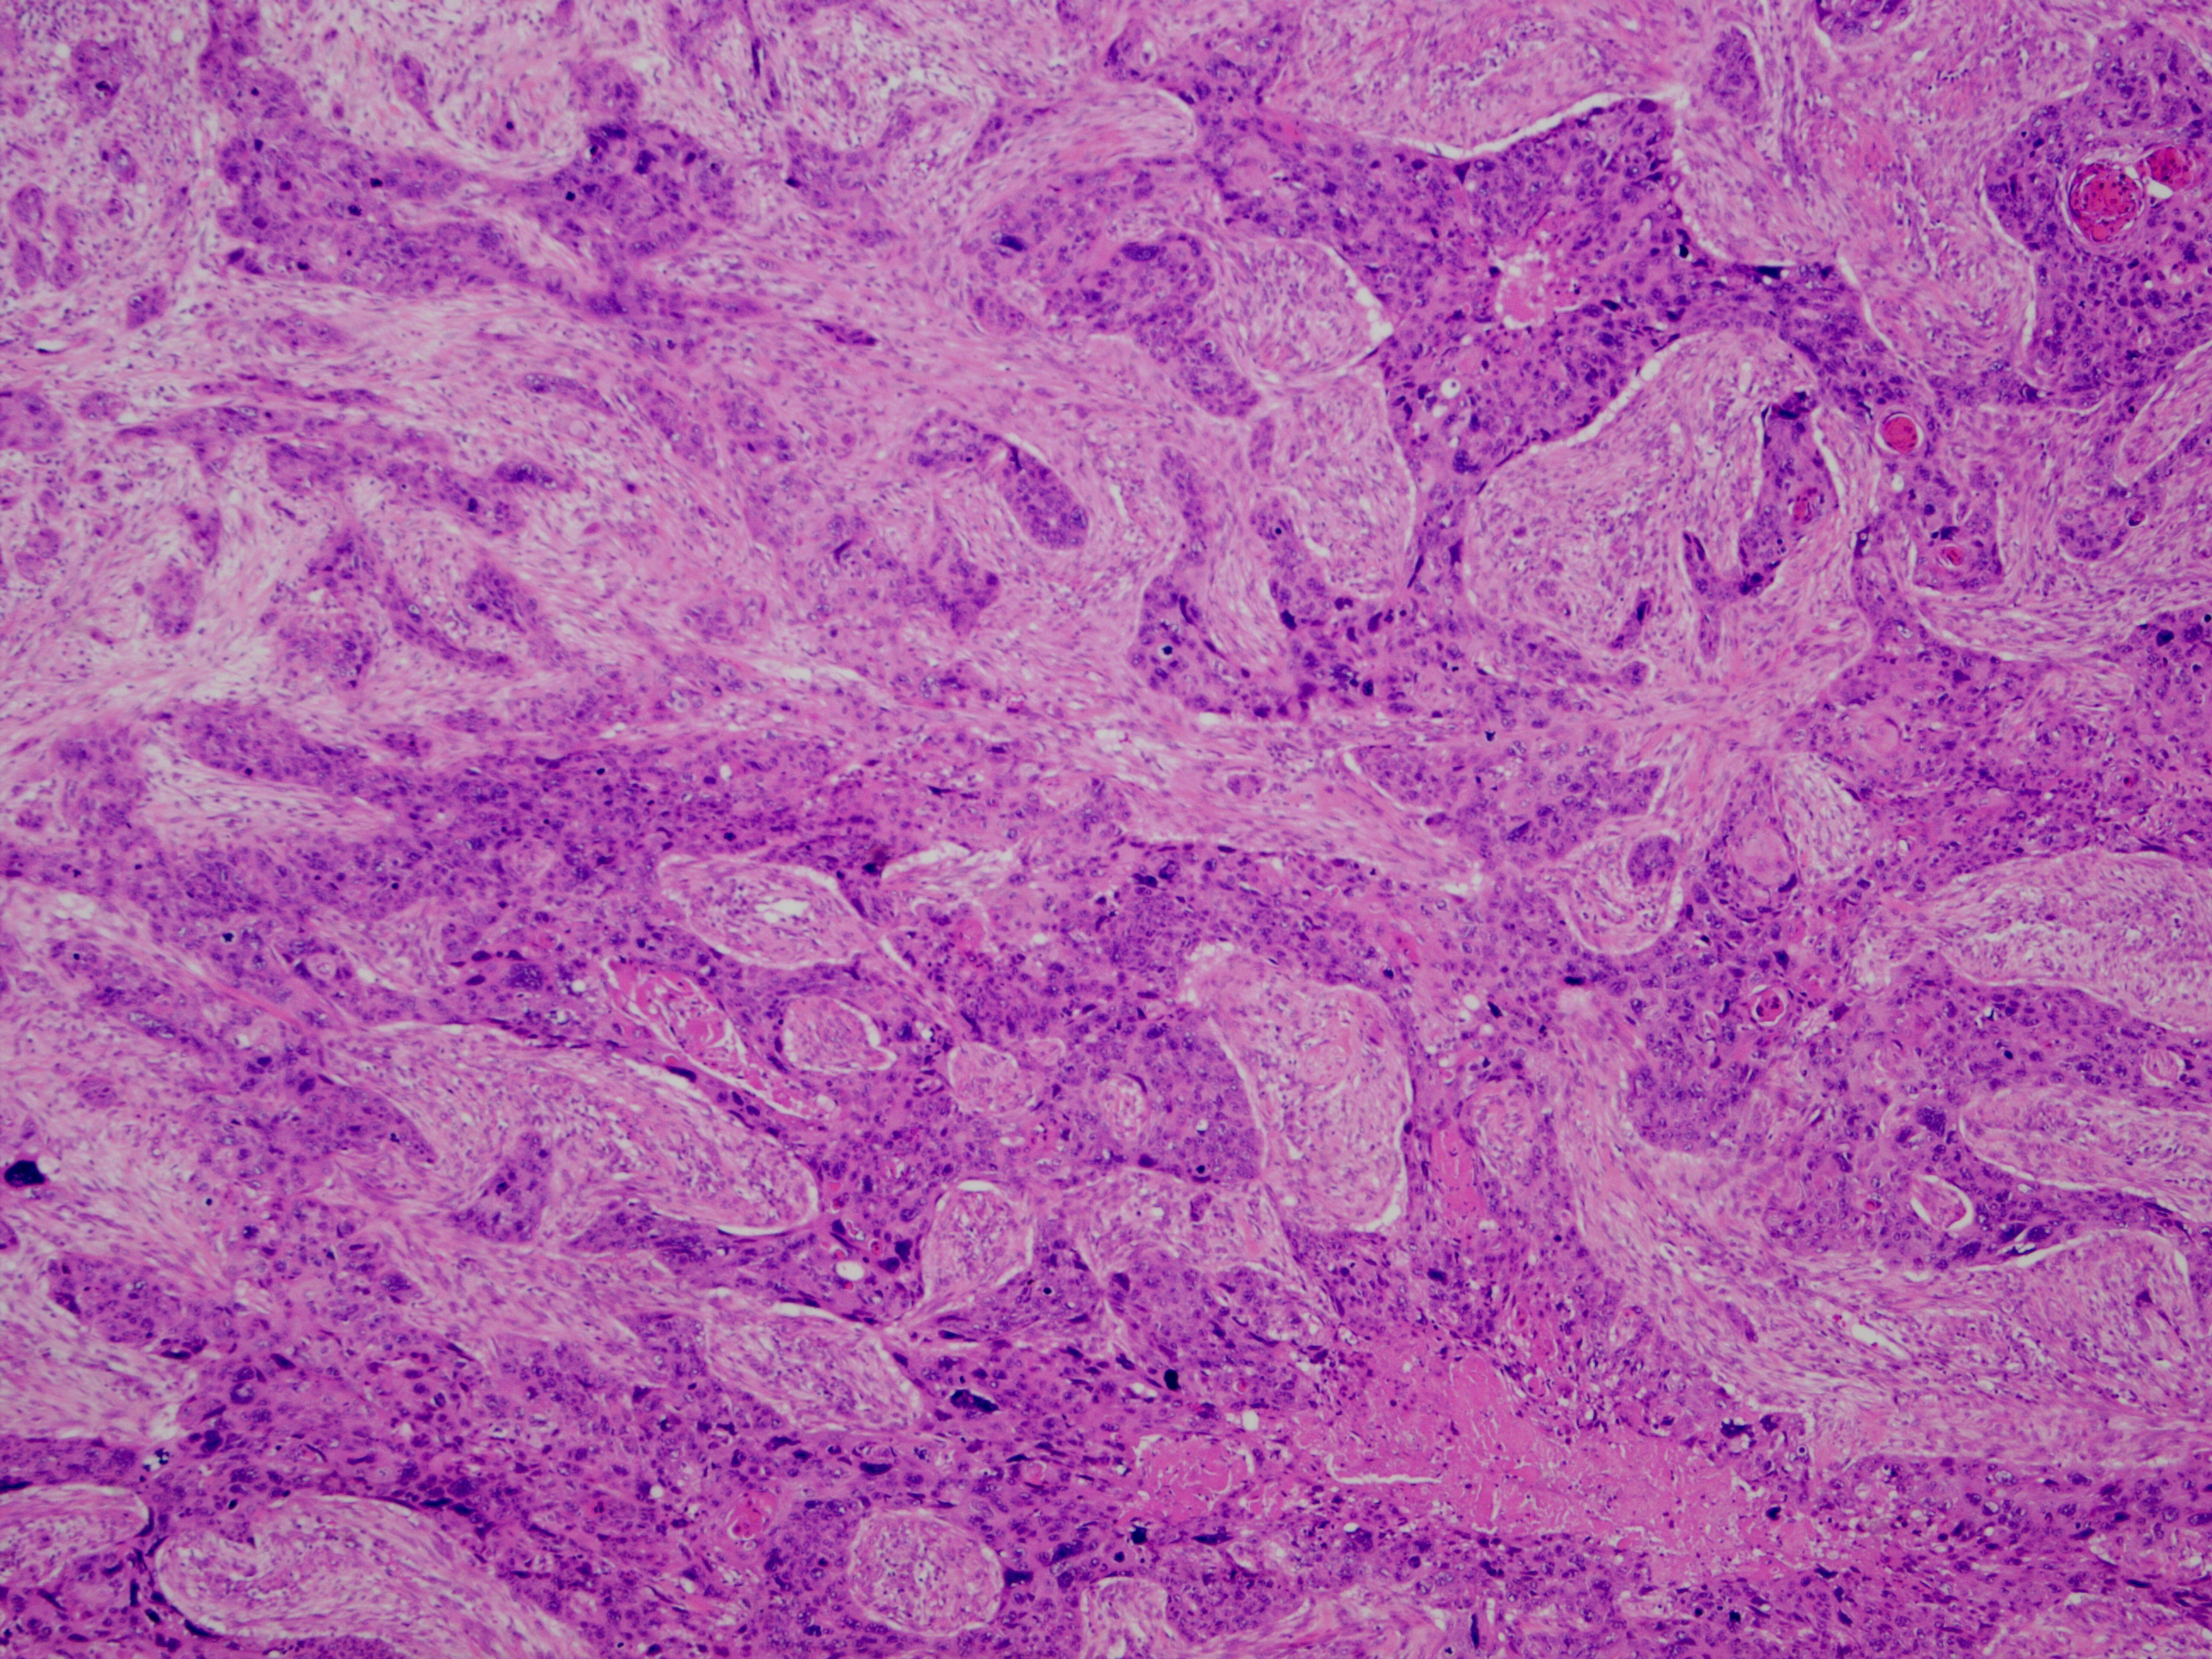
(H&E, 4× objective)
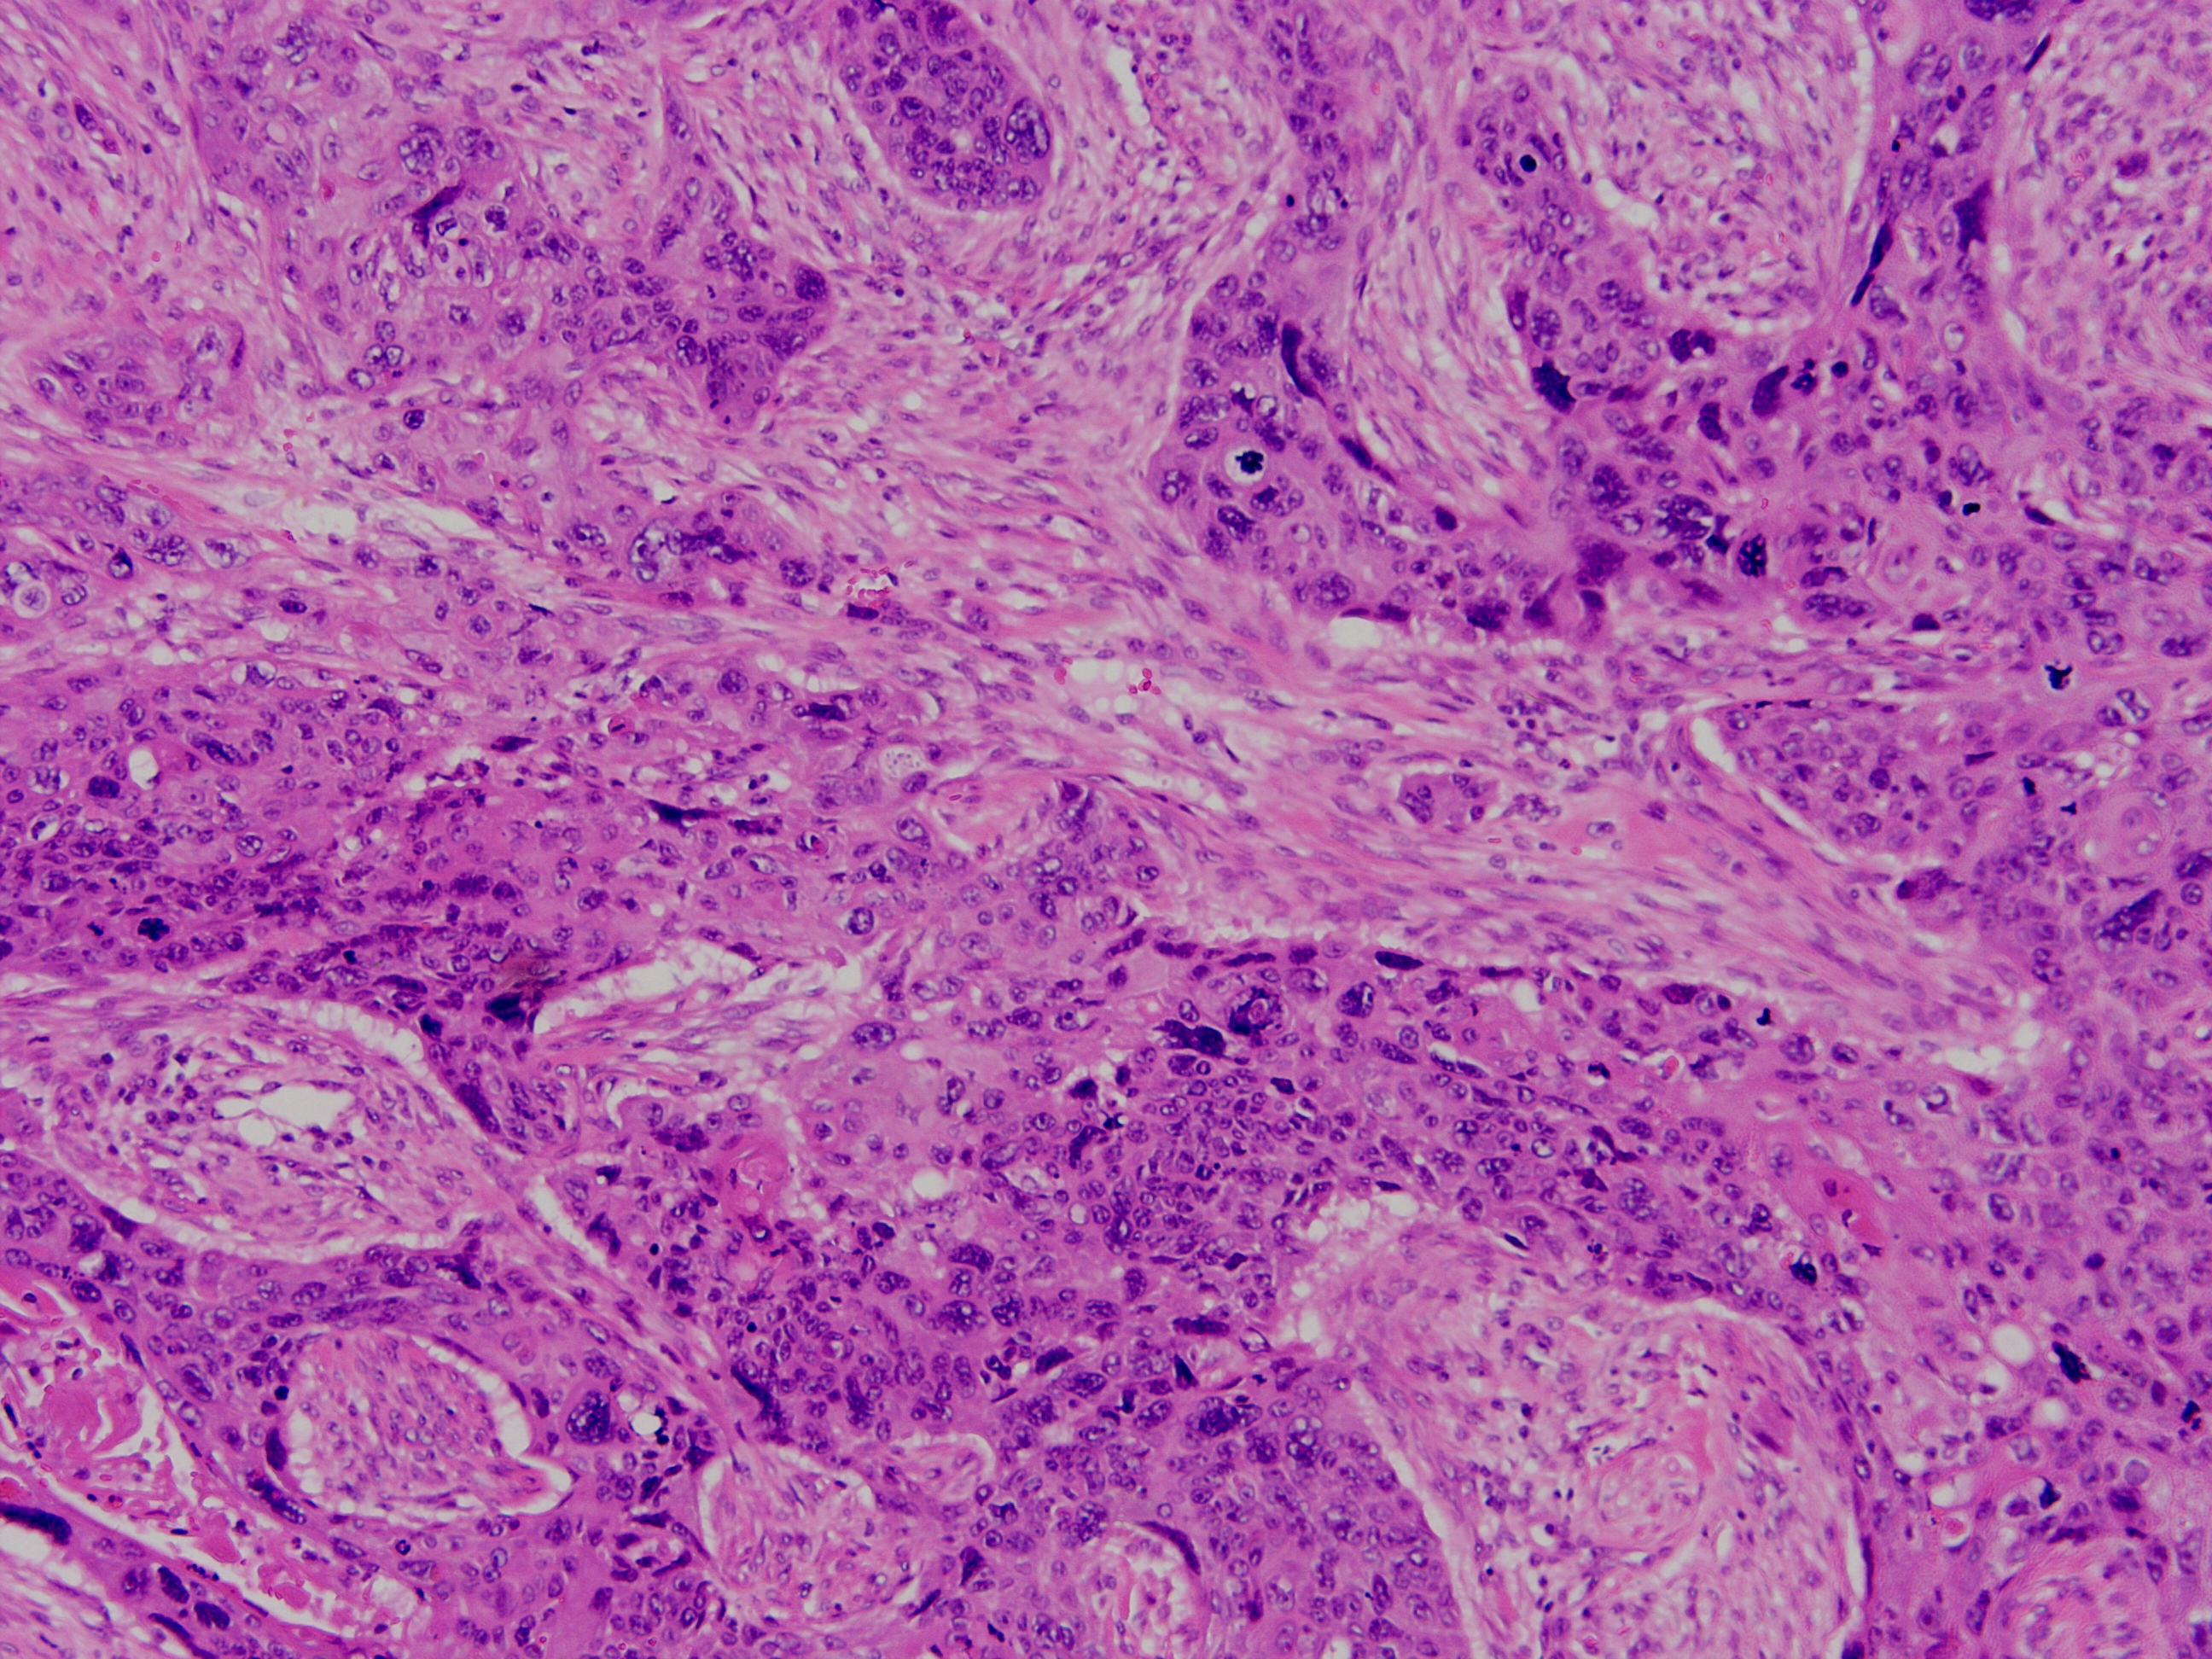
(H&E, 10× objective)
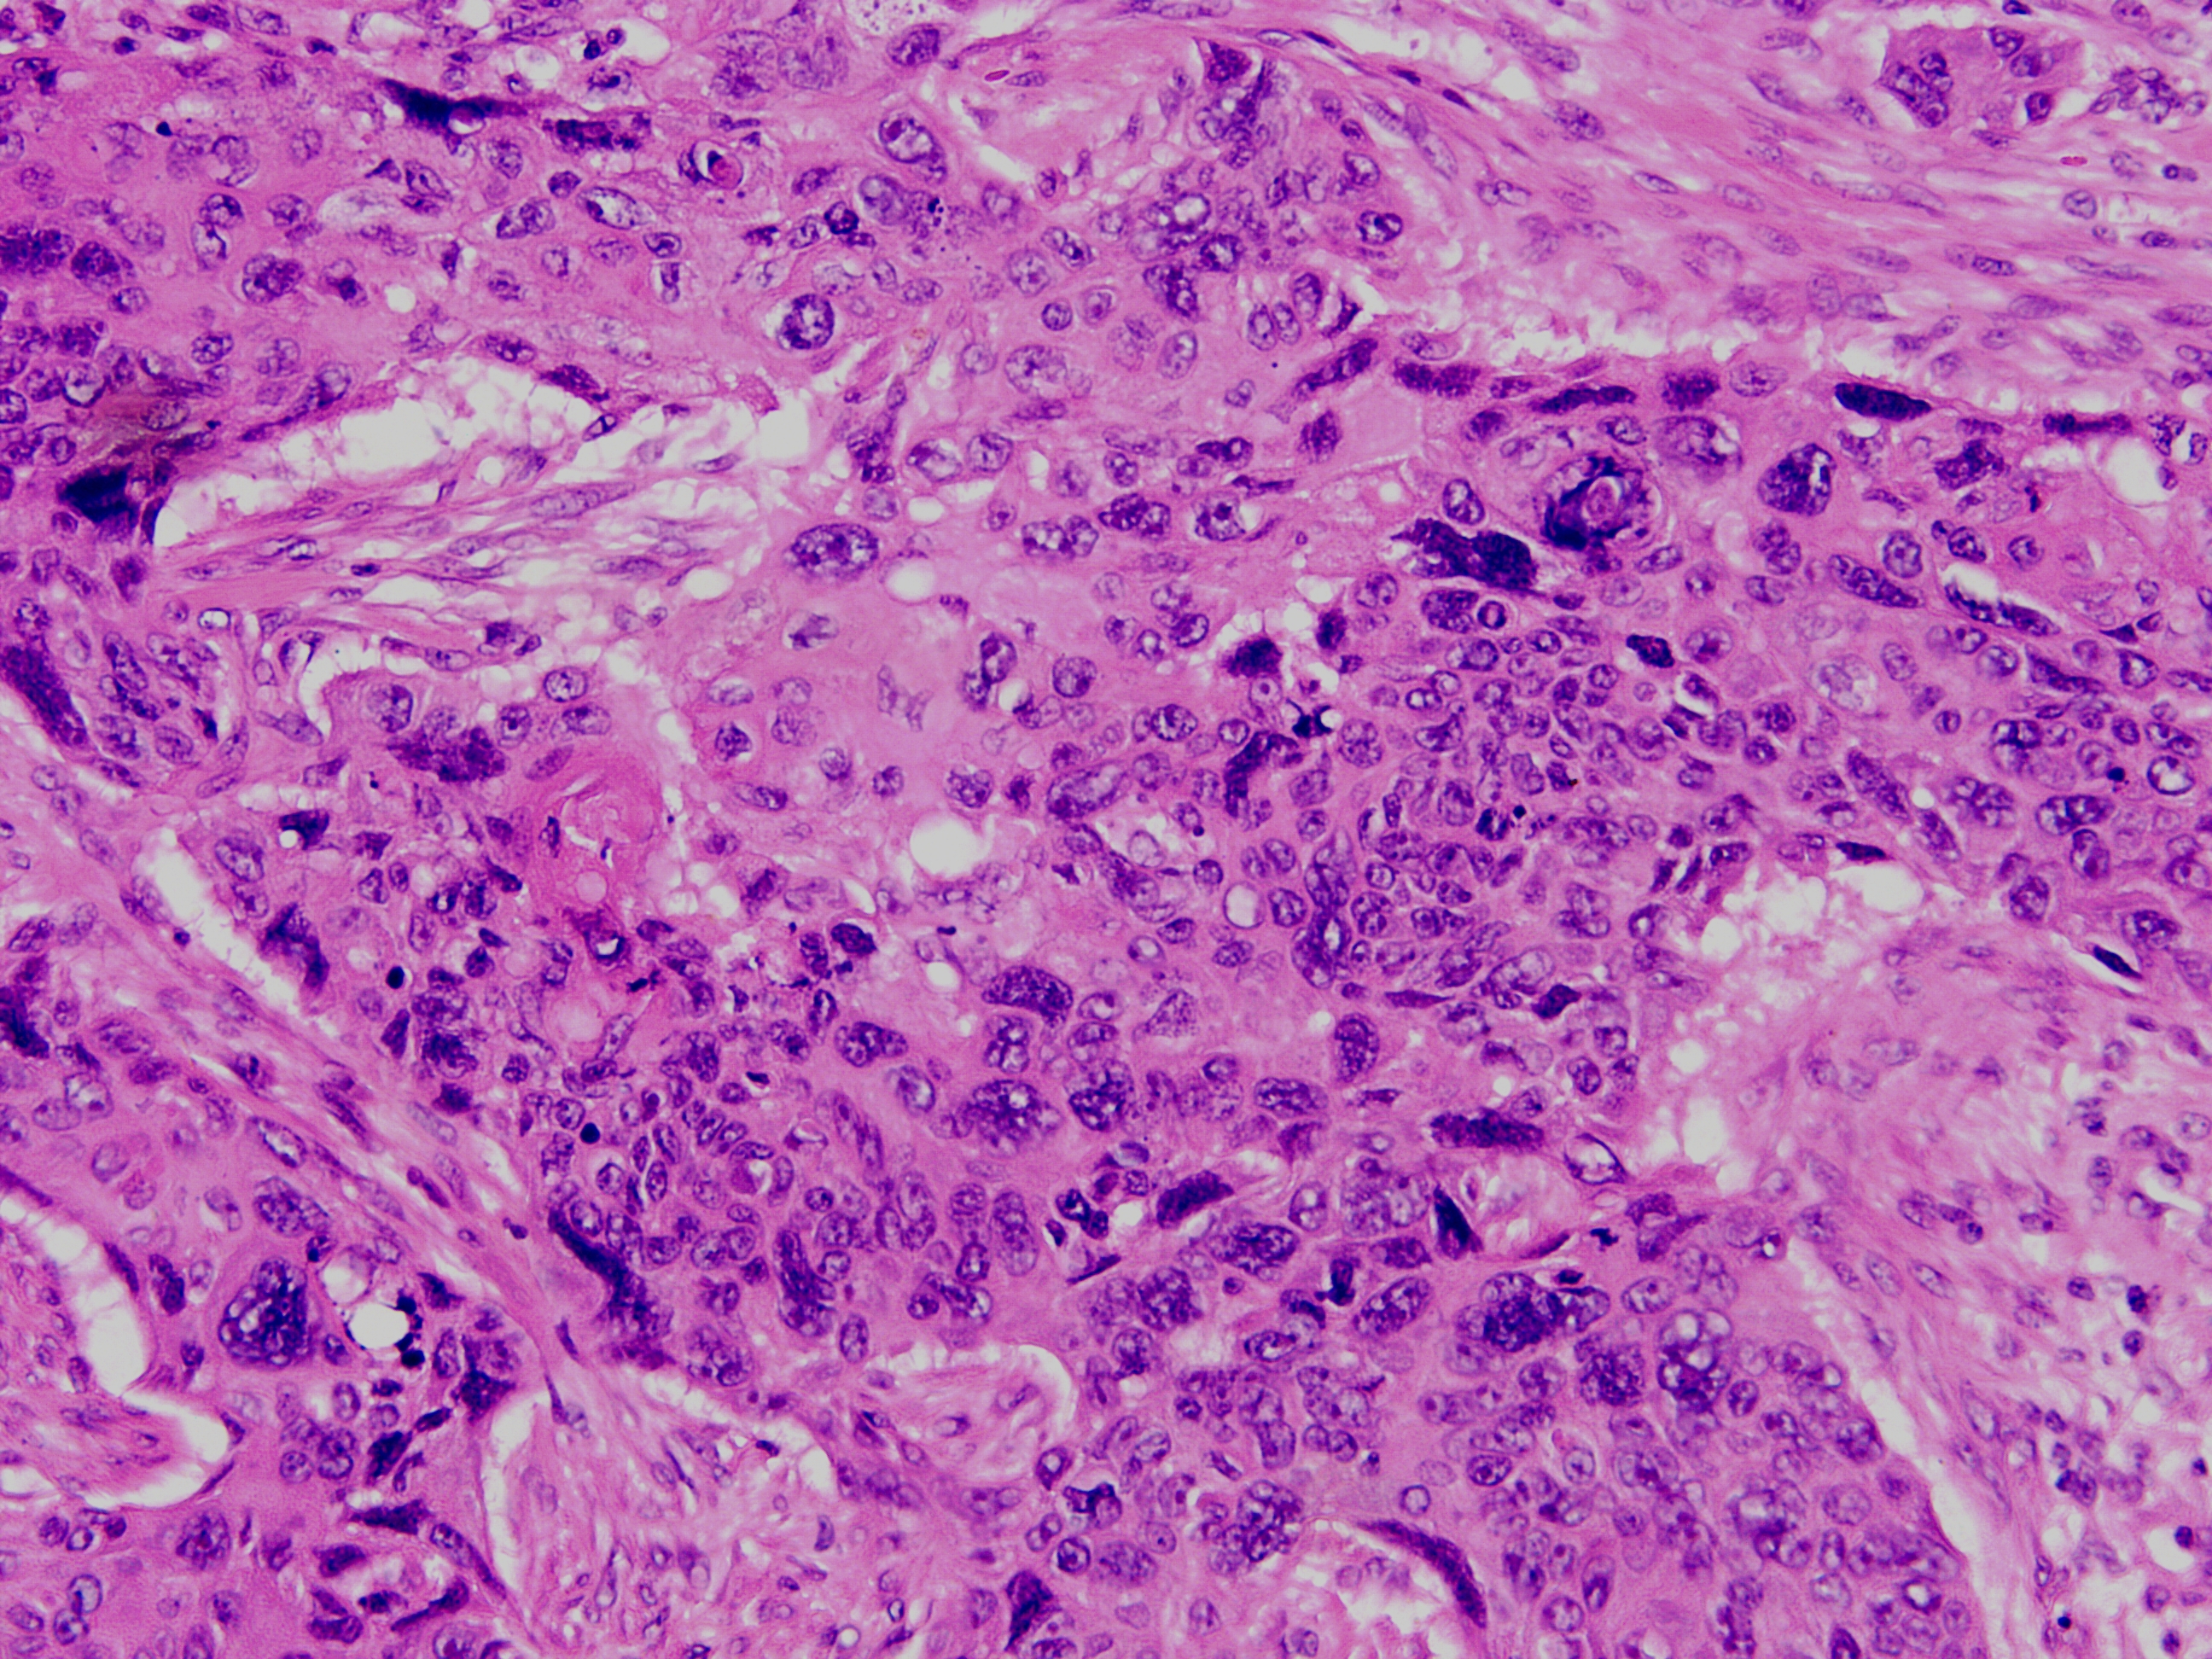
(H&E, 20× objective)
H&E section from the tongue showing the central part of the tumor.
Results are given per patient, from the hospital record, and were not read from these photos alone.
Diagnosis: oral squamous cell carcinoma
Histologic grade: poorly differentiated
Vascular invasion: none recorded
Perineural invasion: yes
Lymph node metastasis: yes
Surgical margin: clear of tumor